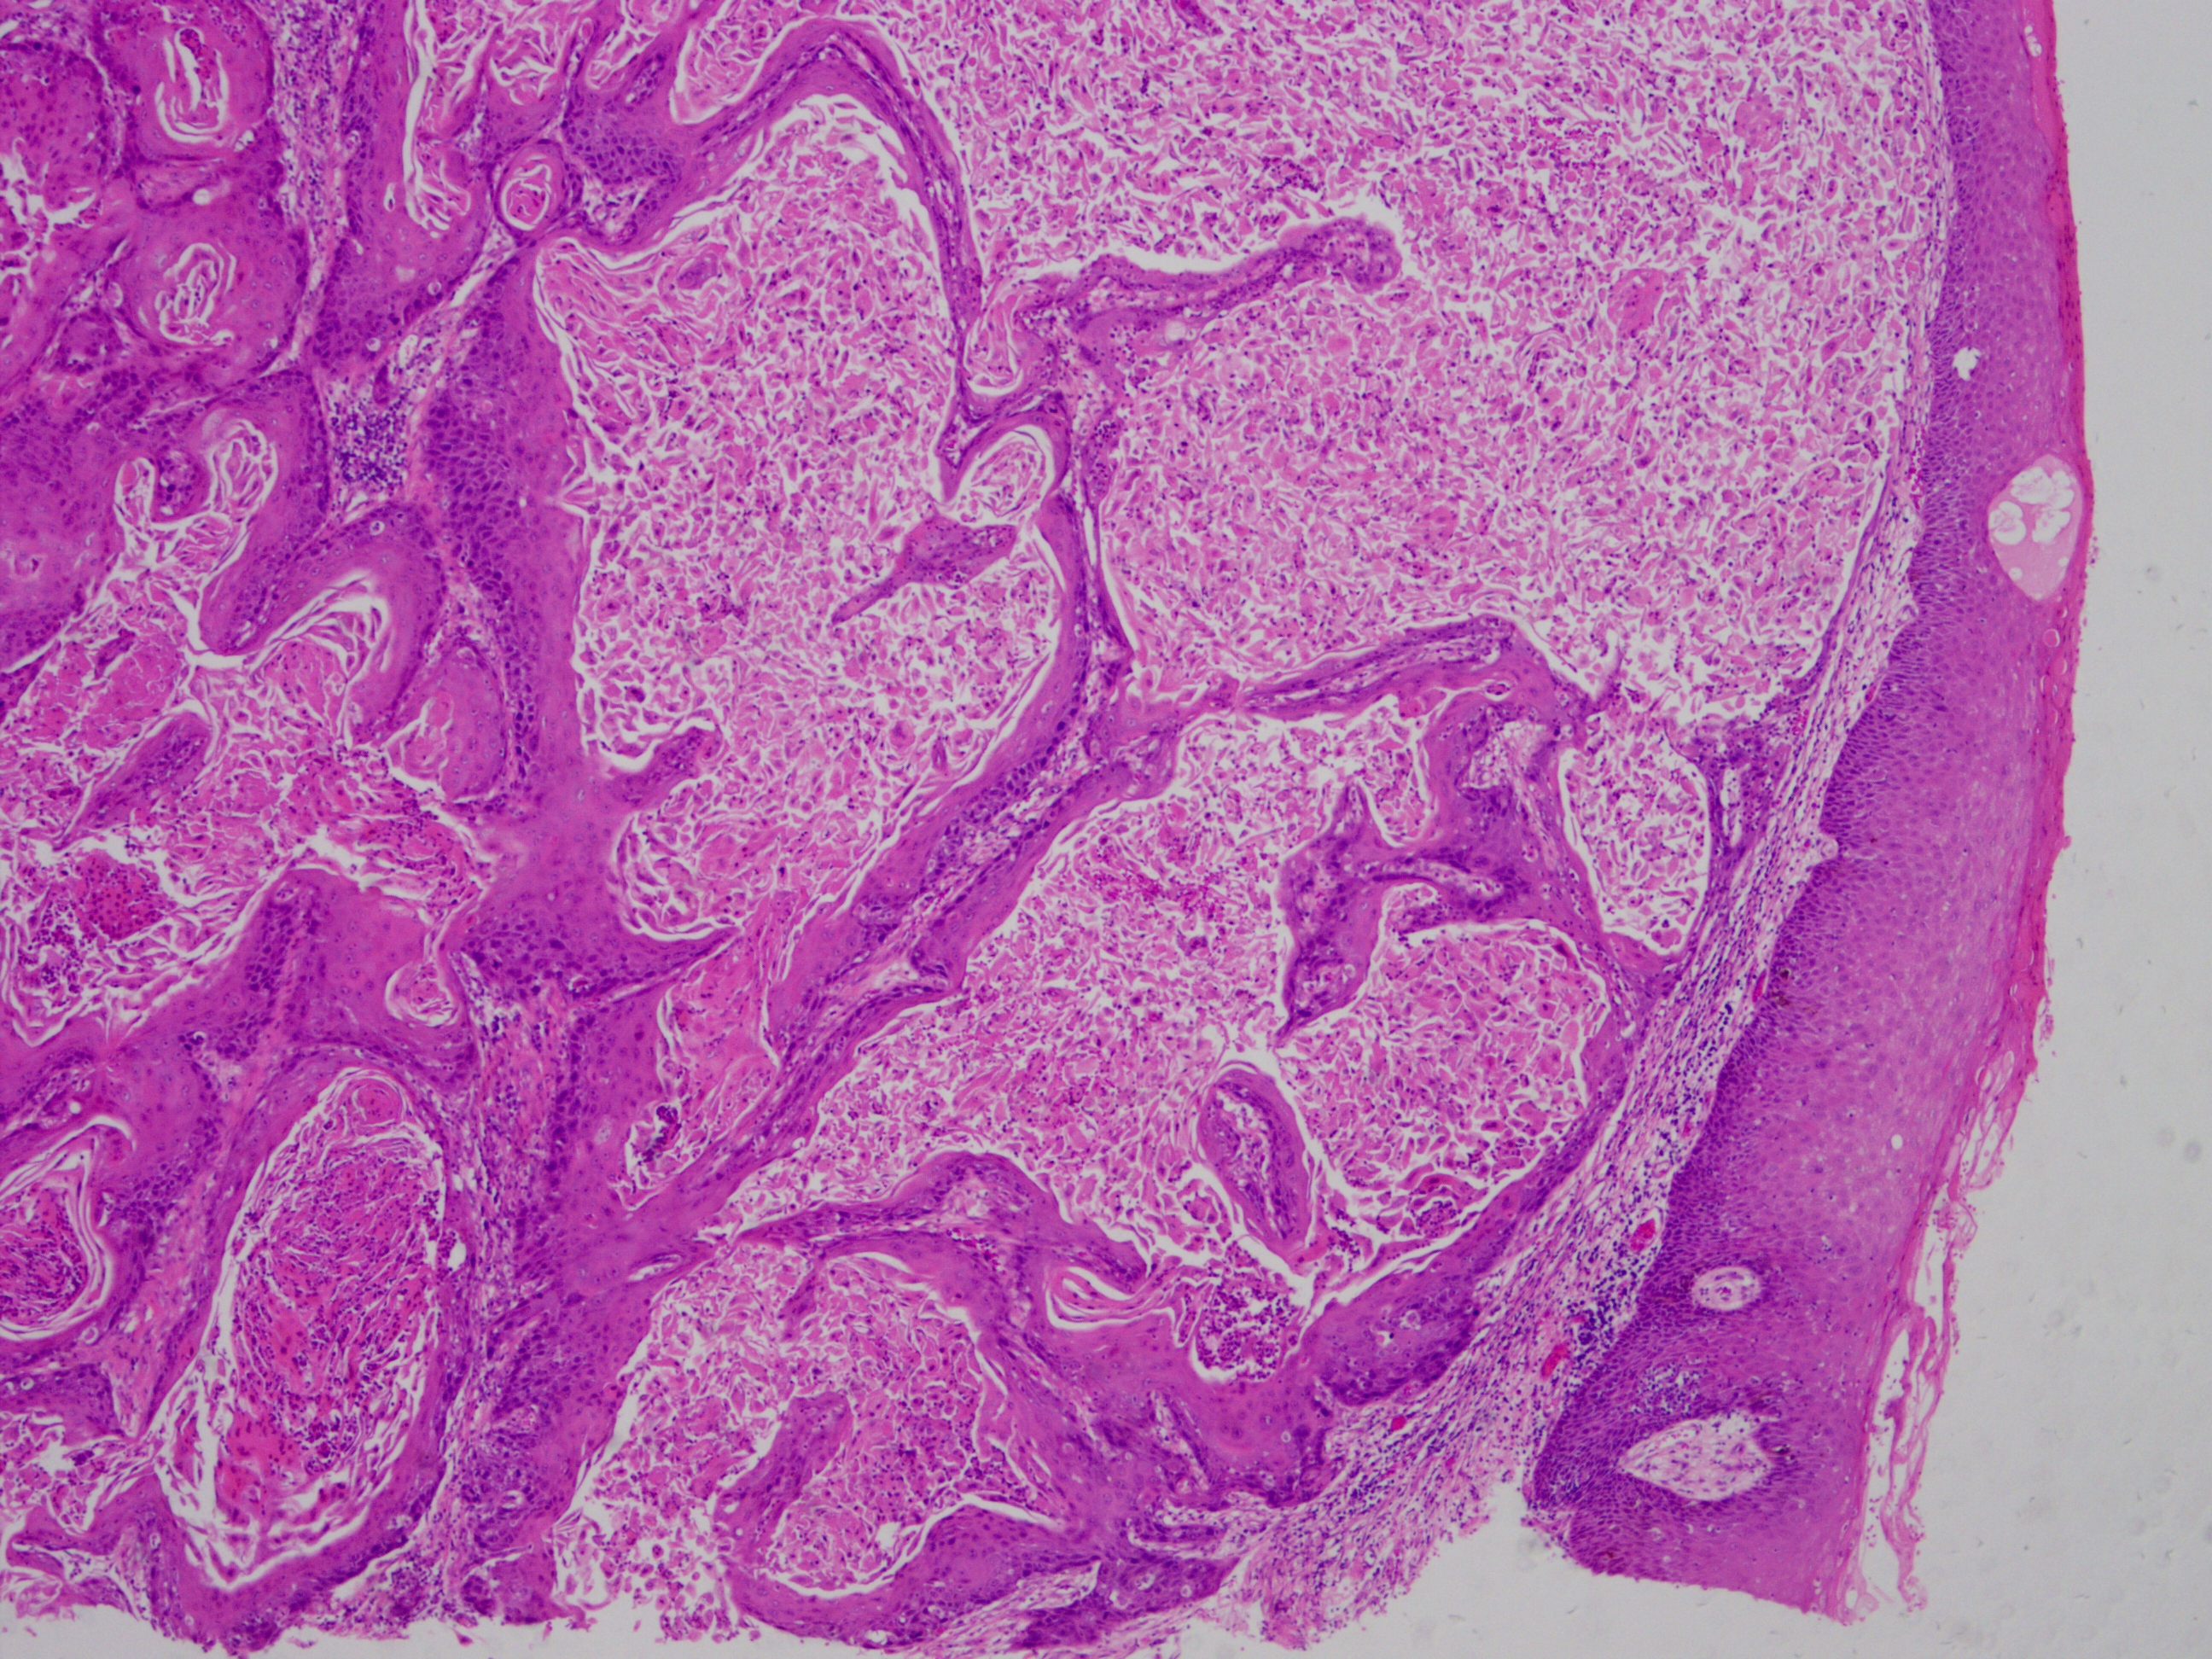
(H&E, total magnification 40×)
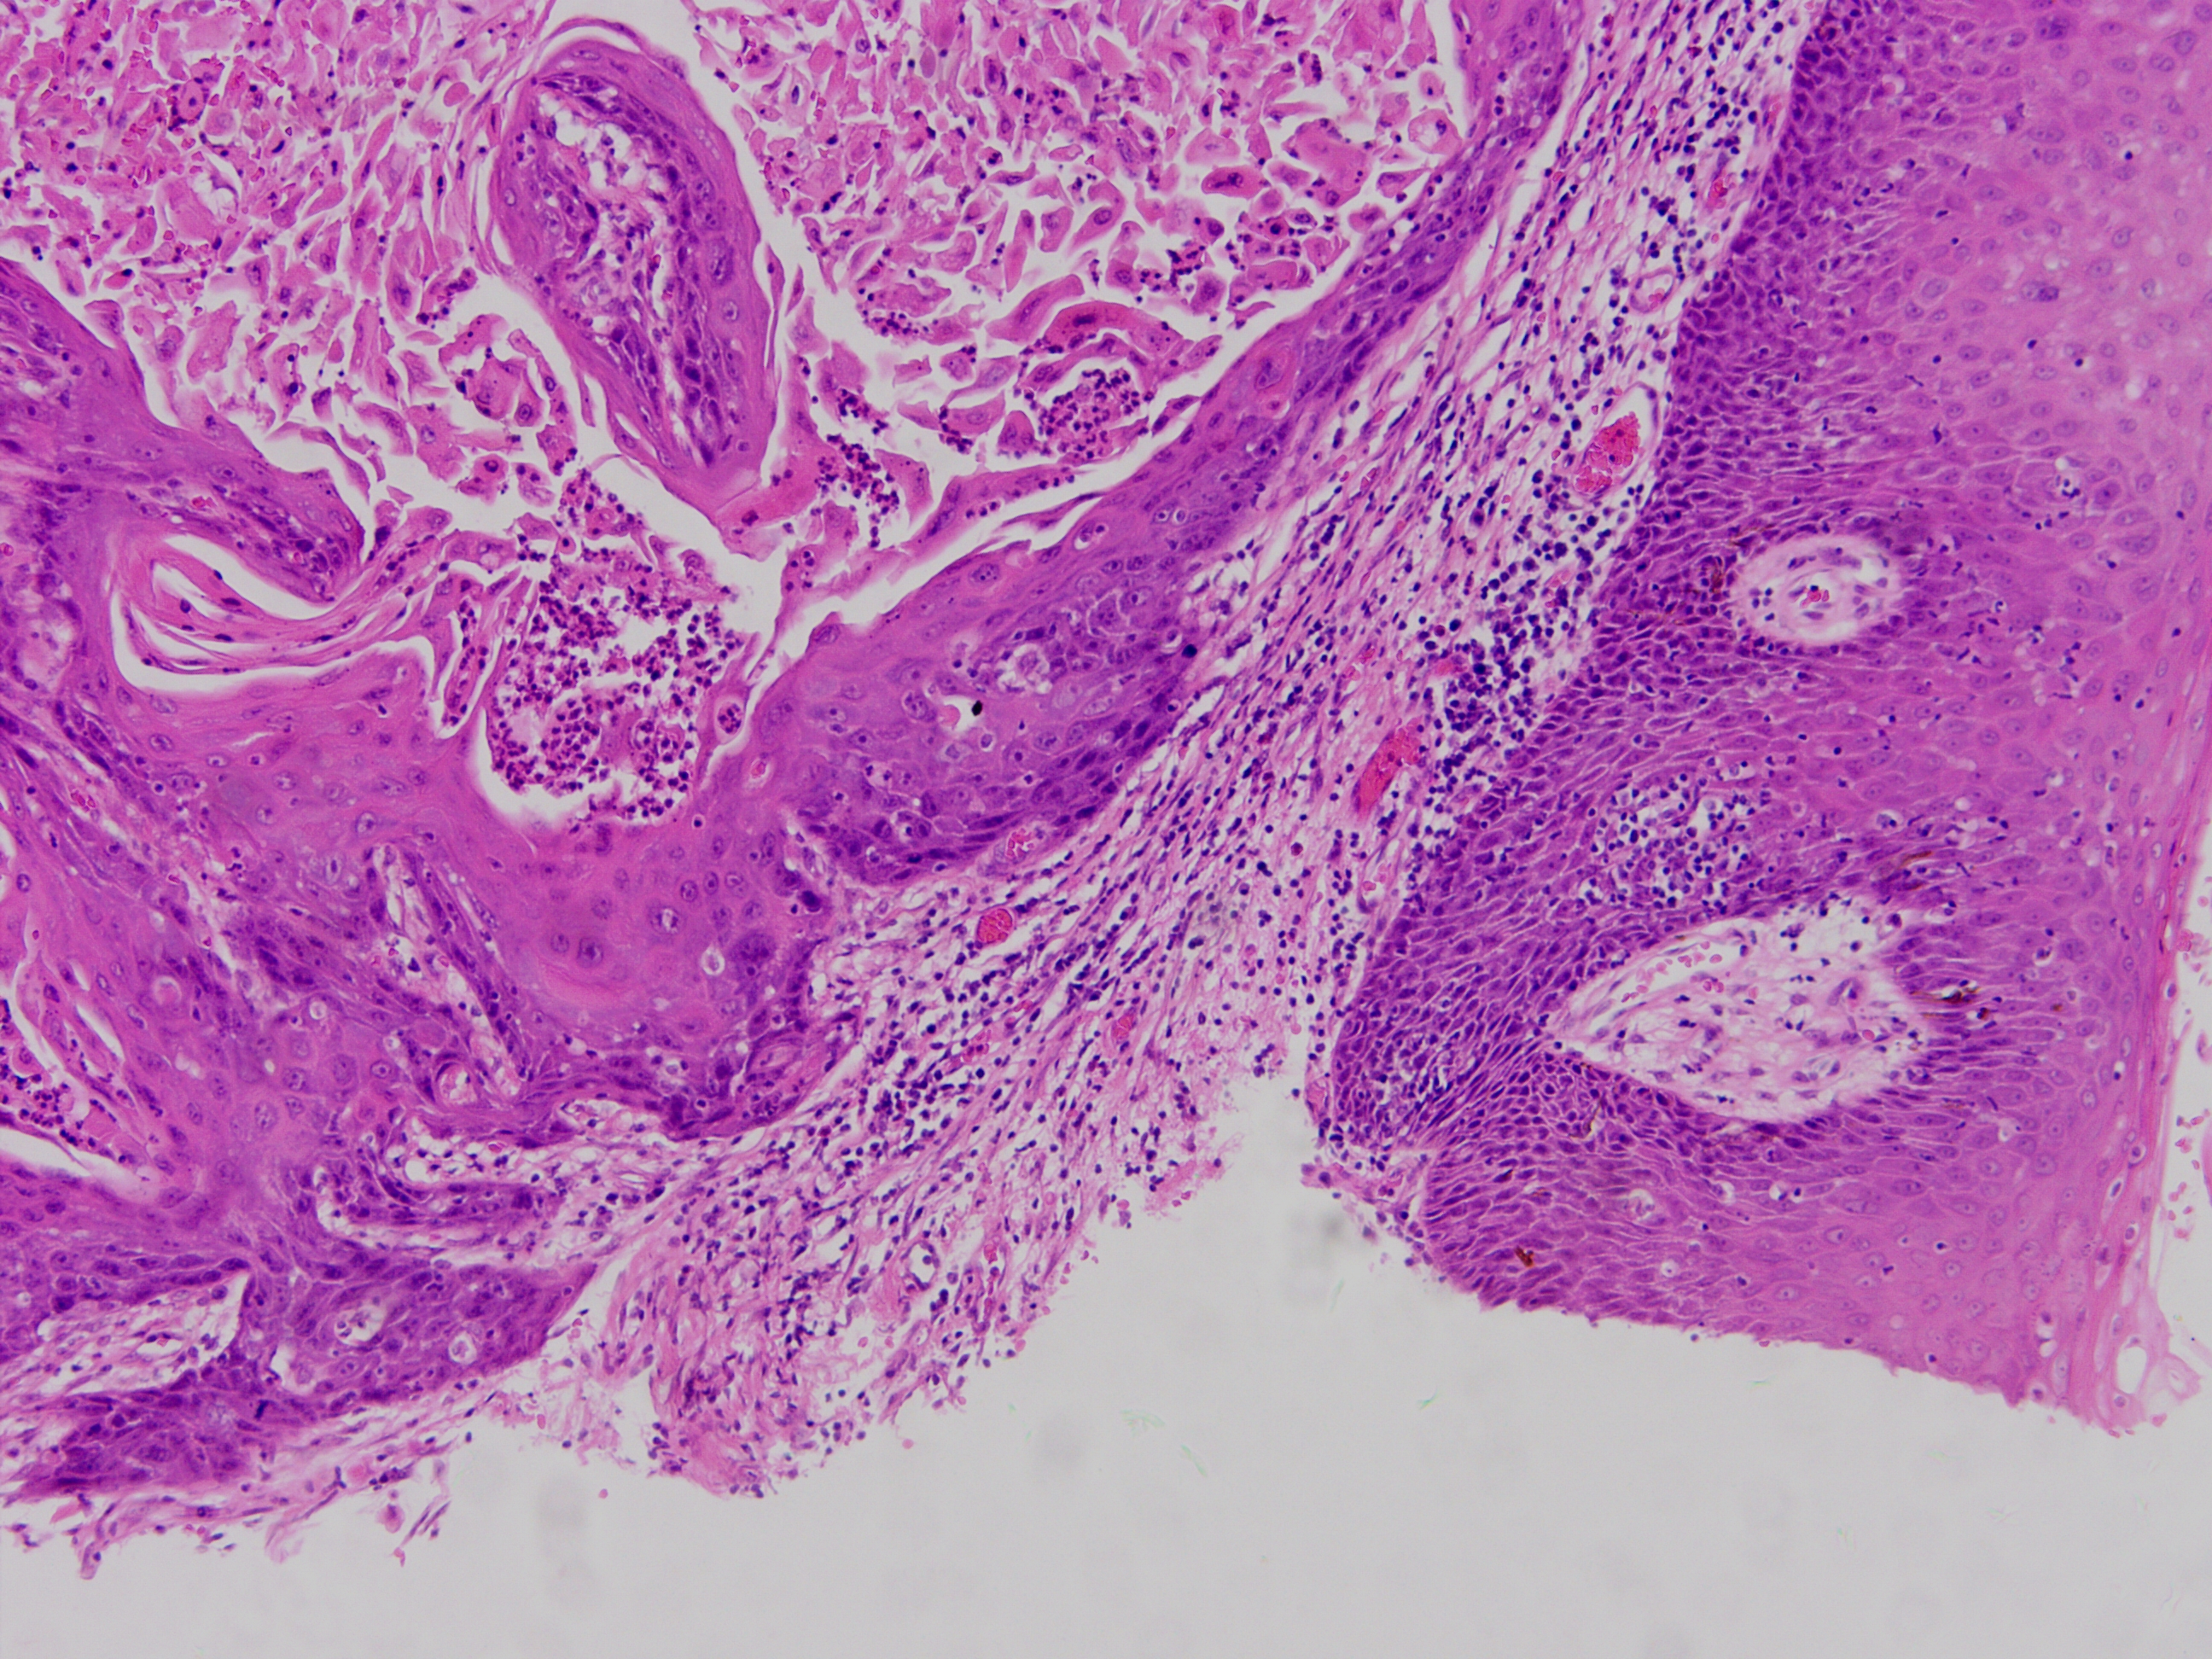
(H&E, total magnification 100×)
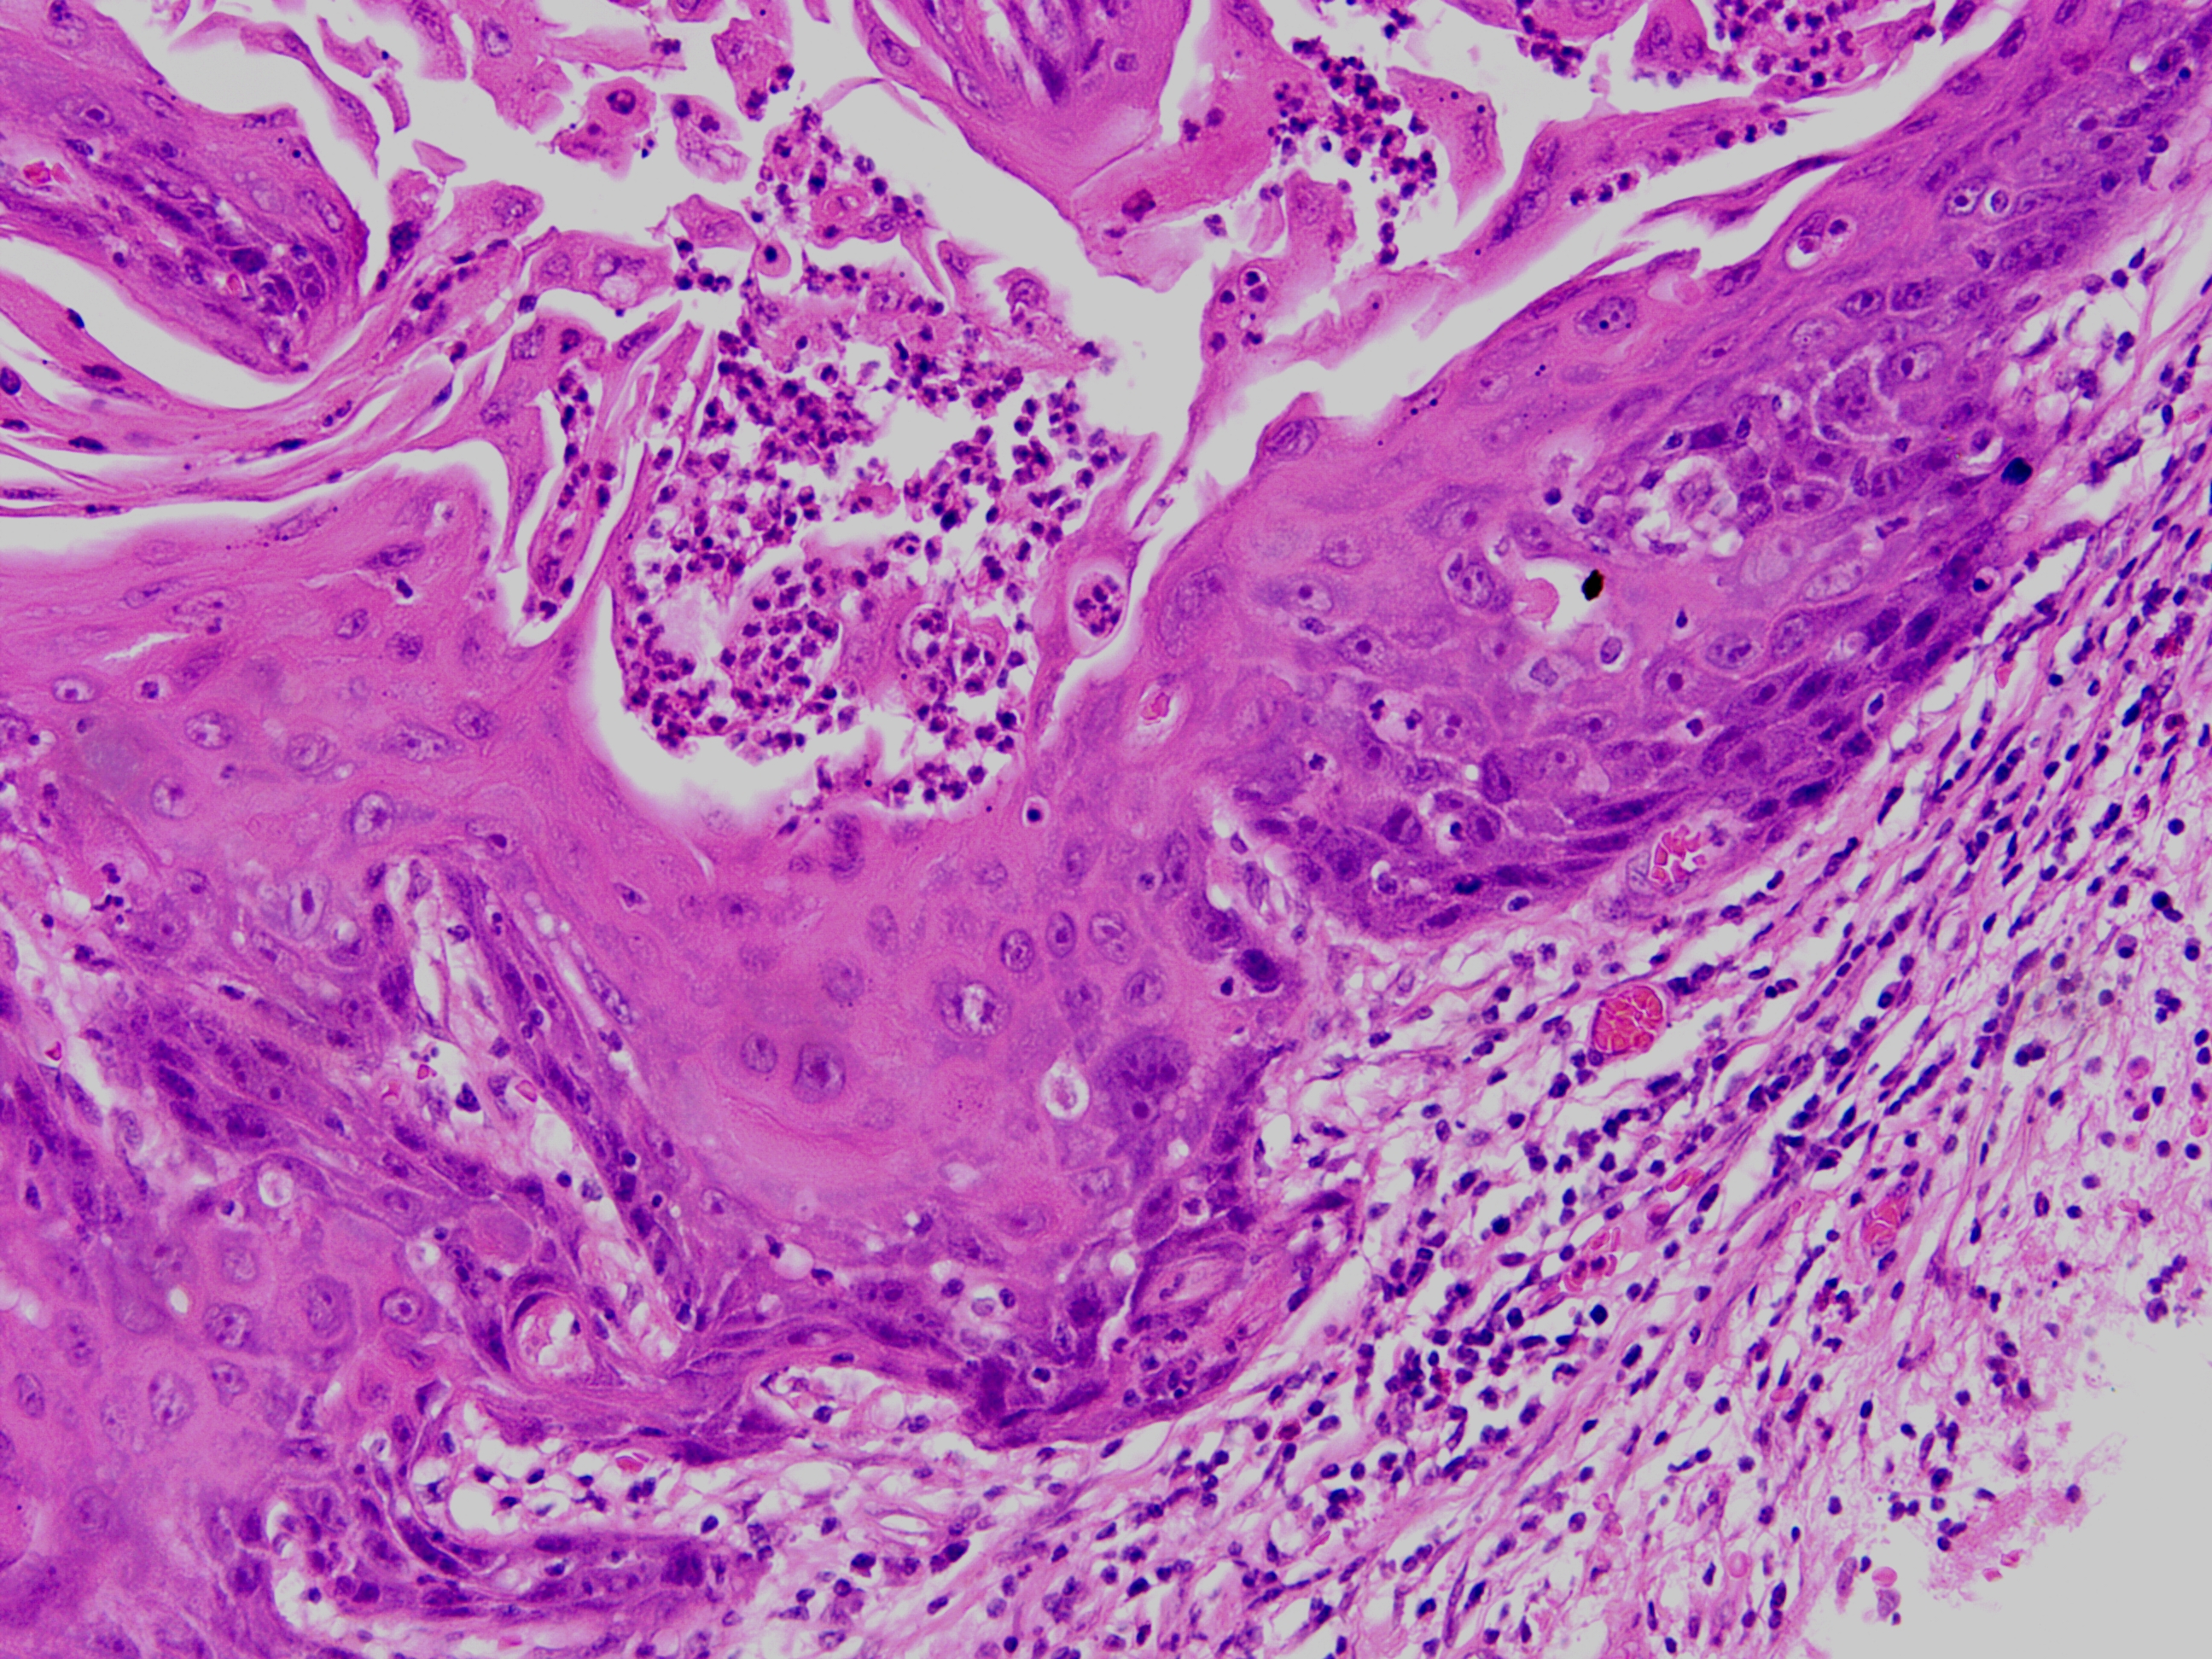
(H&E, total magnification 200×)
Formalin-fixed, paraffin-embedded tissue from the tongue, stained with H&E; three views of one area from the lesion.
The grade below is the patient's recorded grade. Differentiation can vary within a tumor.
Pathology gave a diagnosis of oral squamous cell carcinoma, well differentiated.